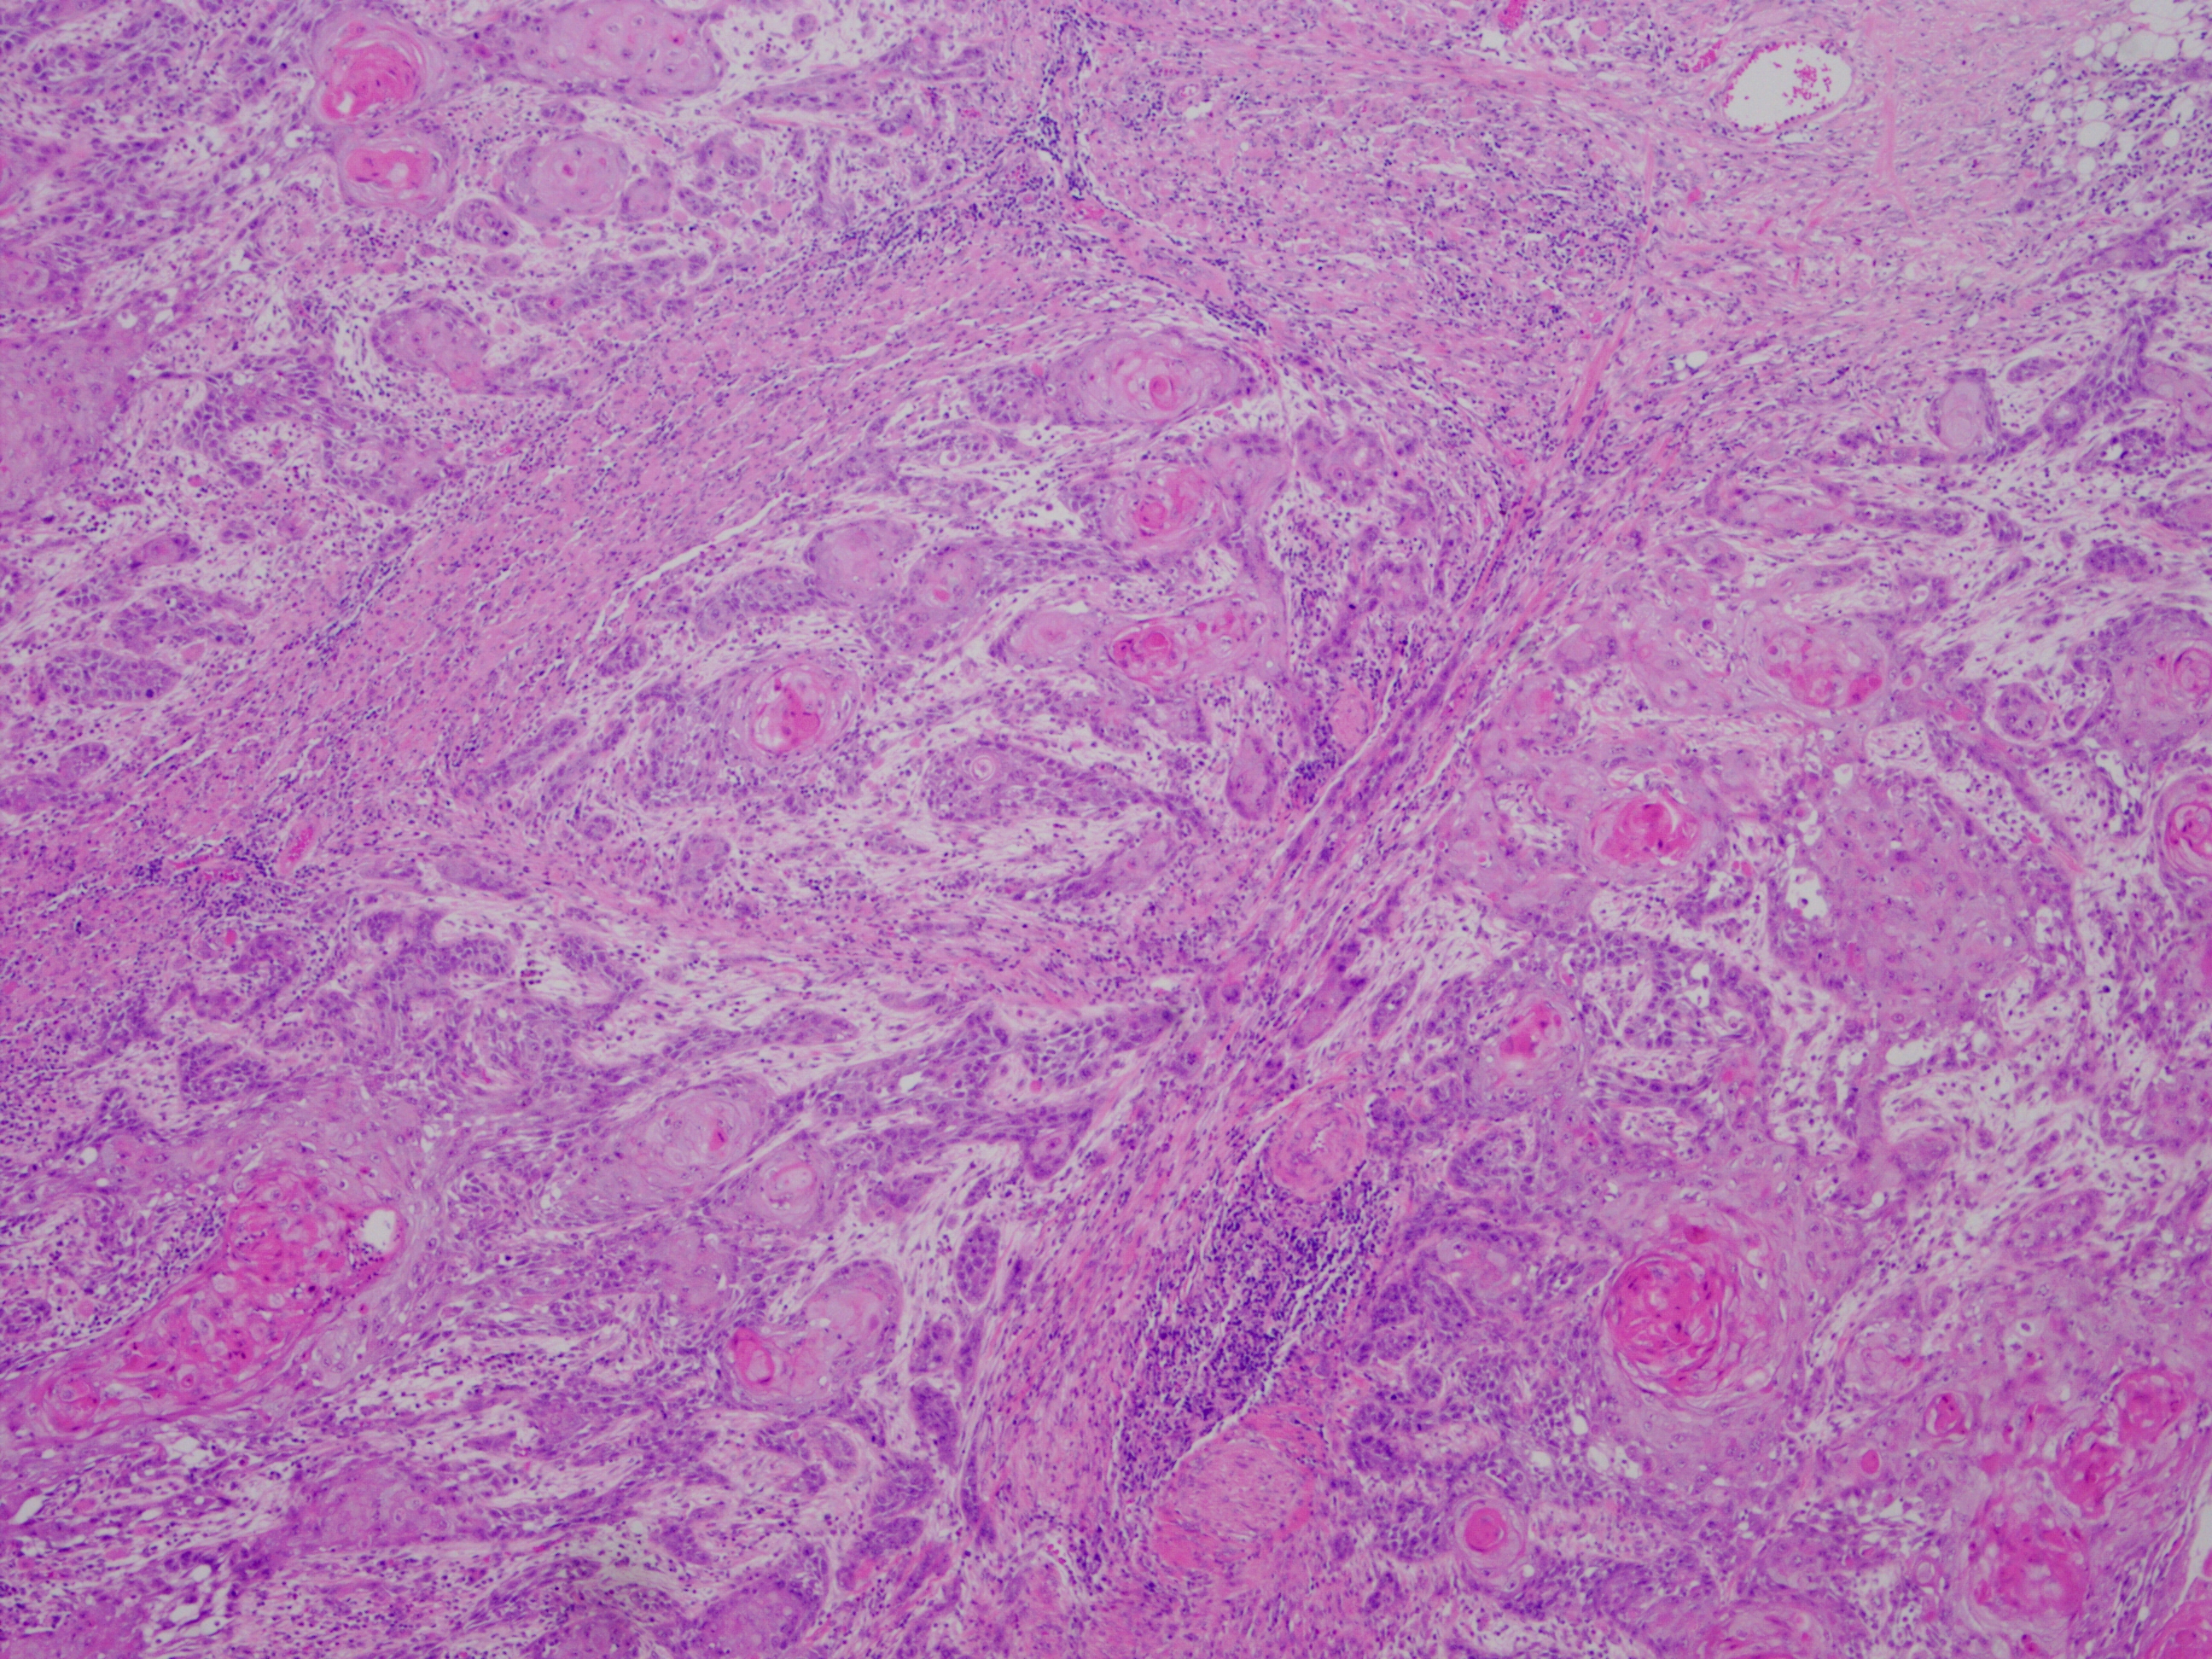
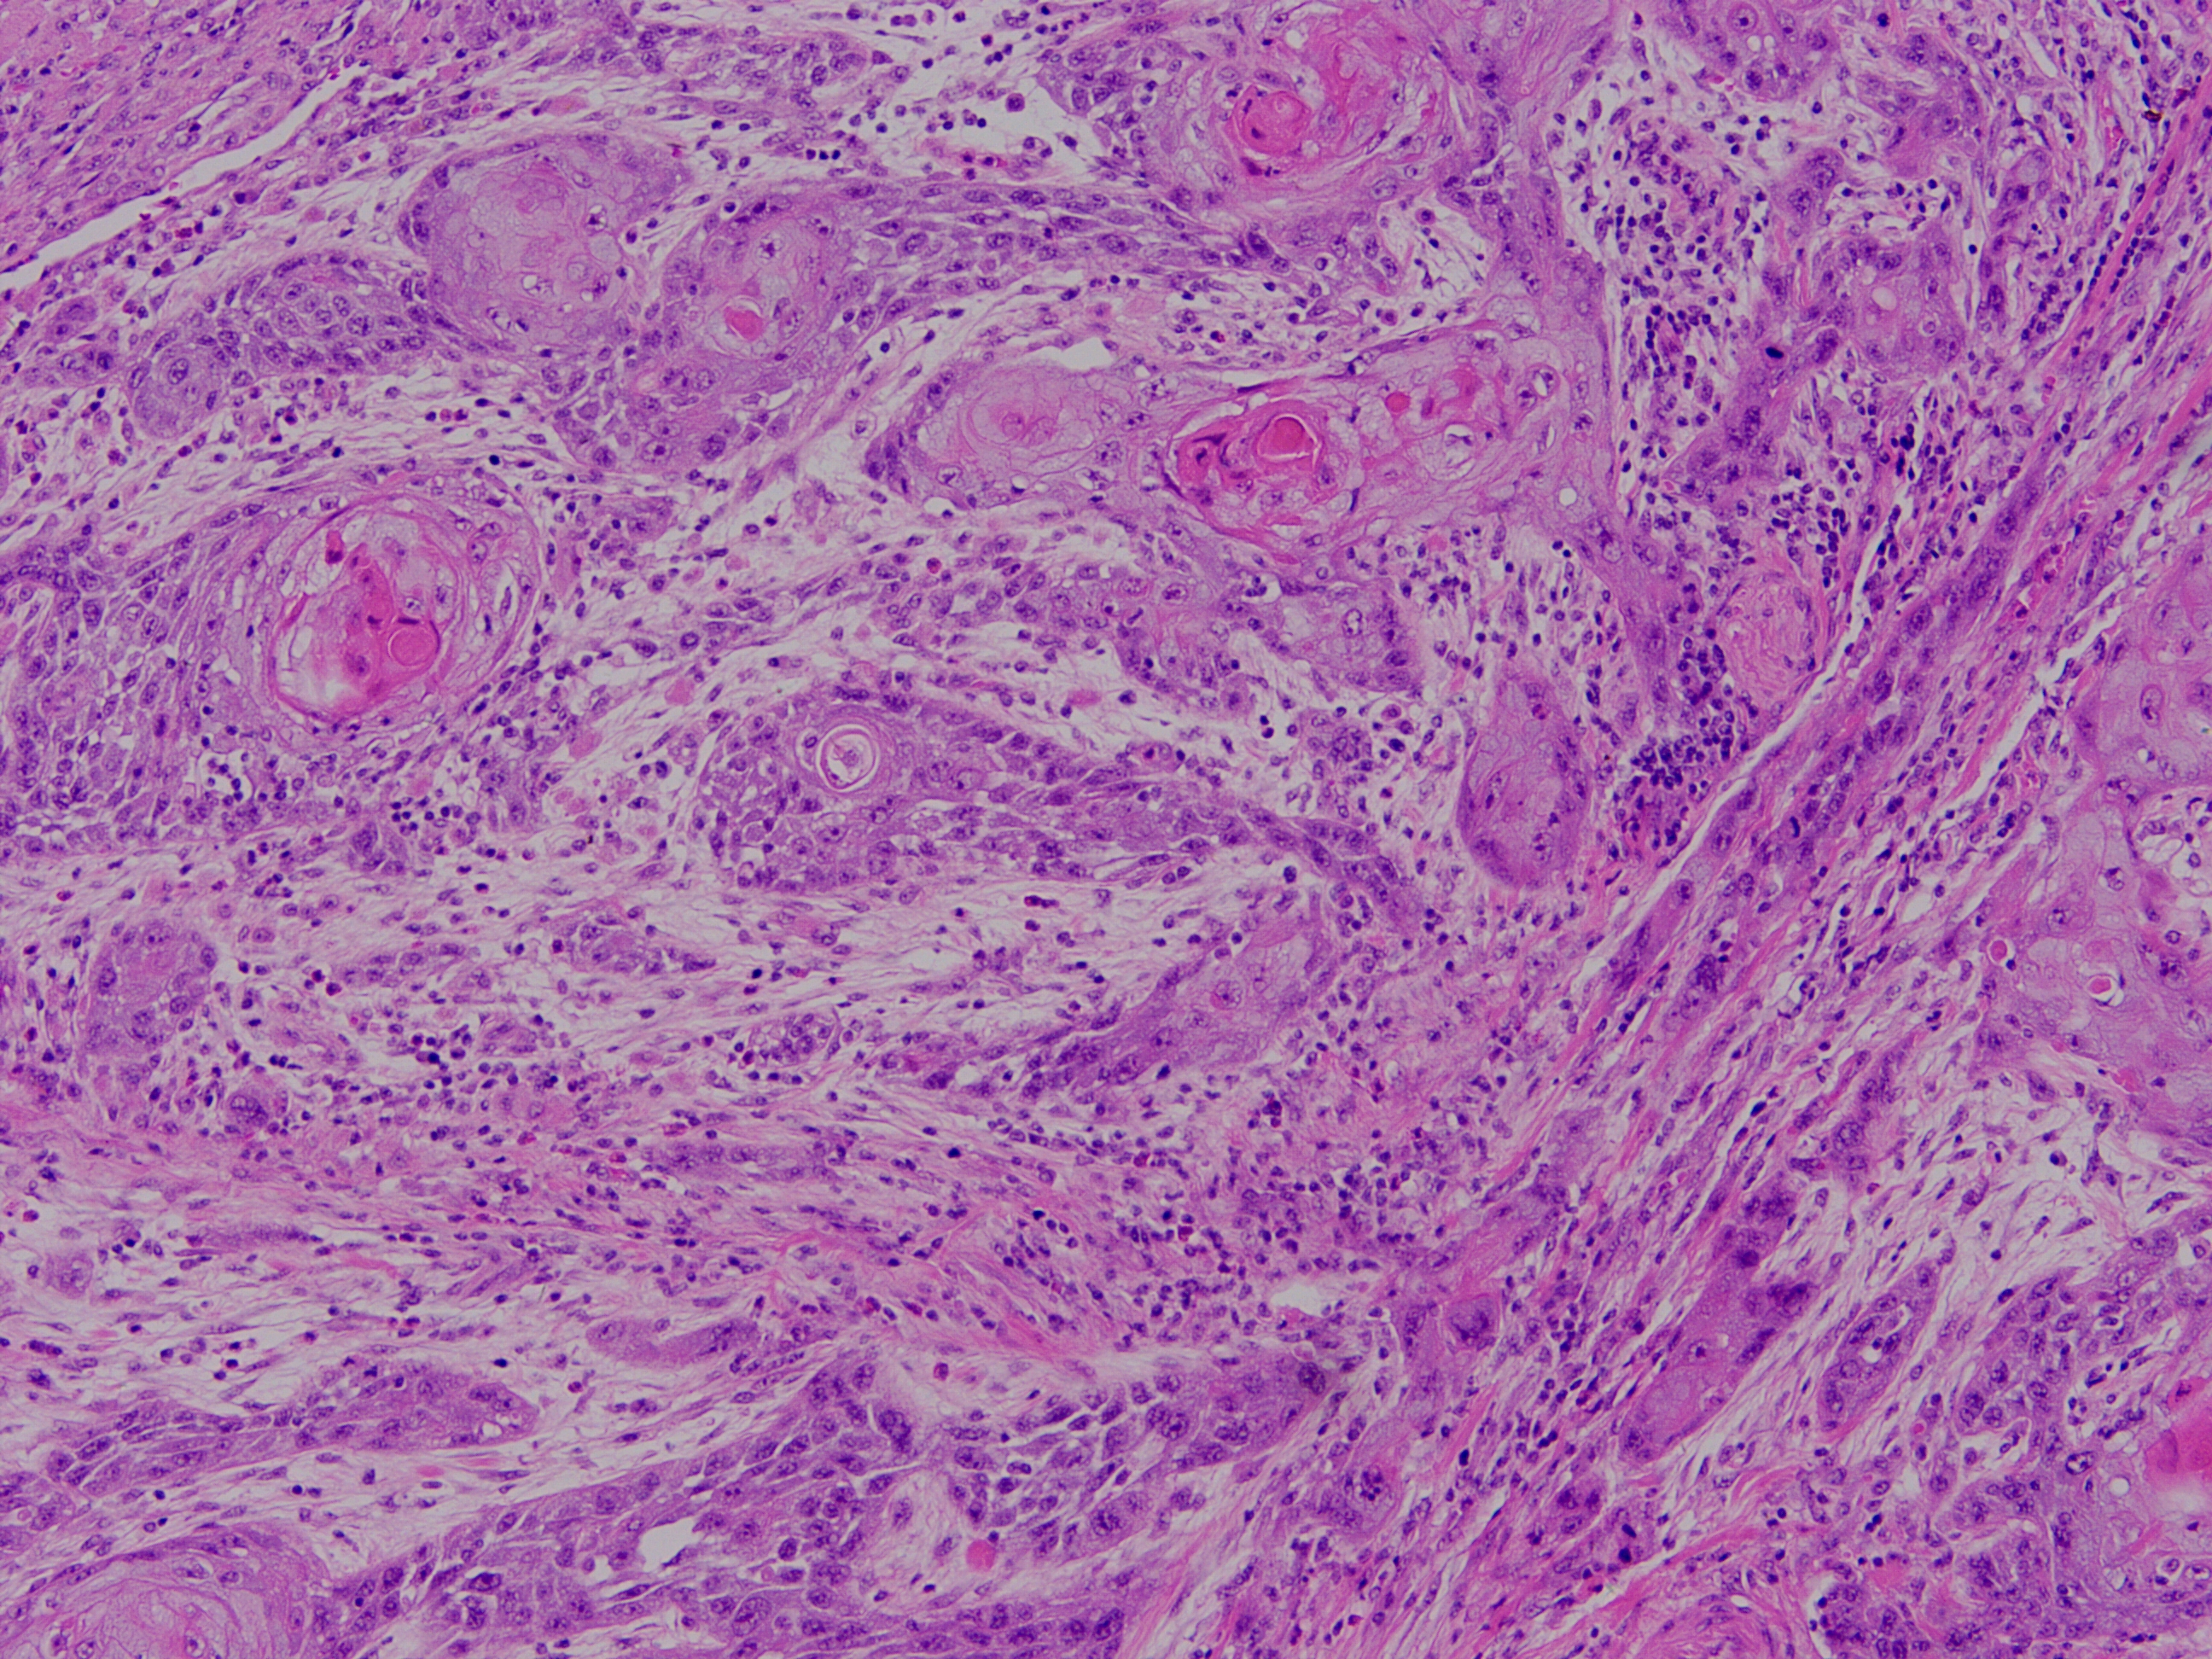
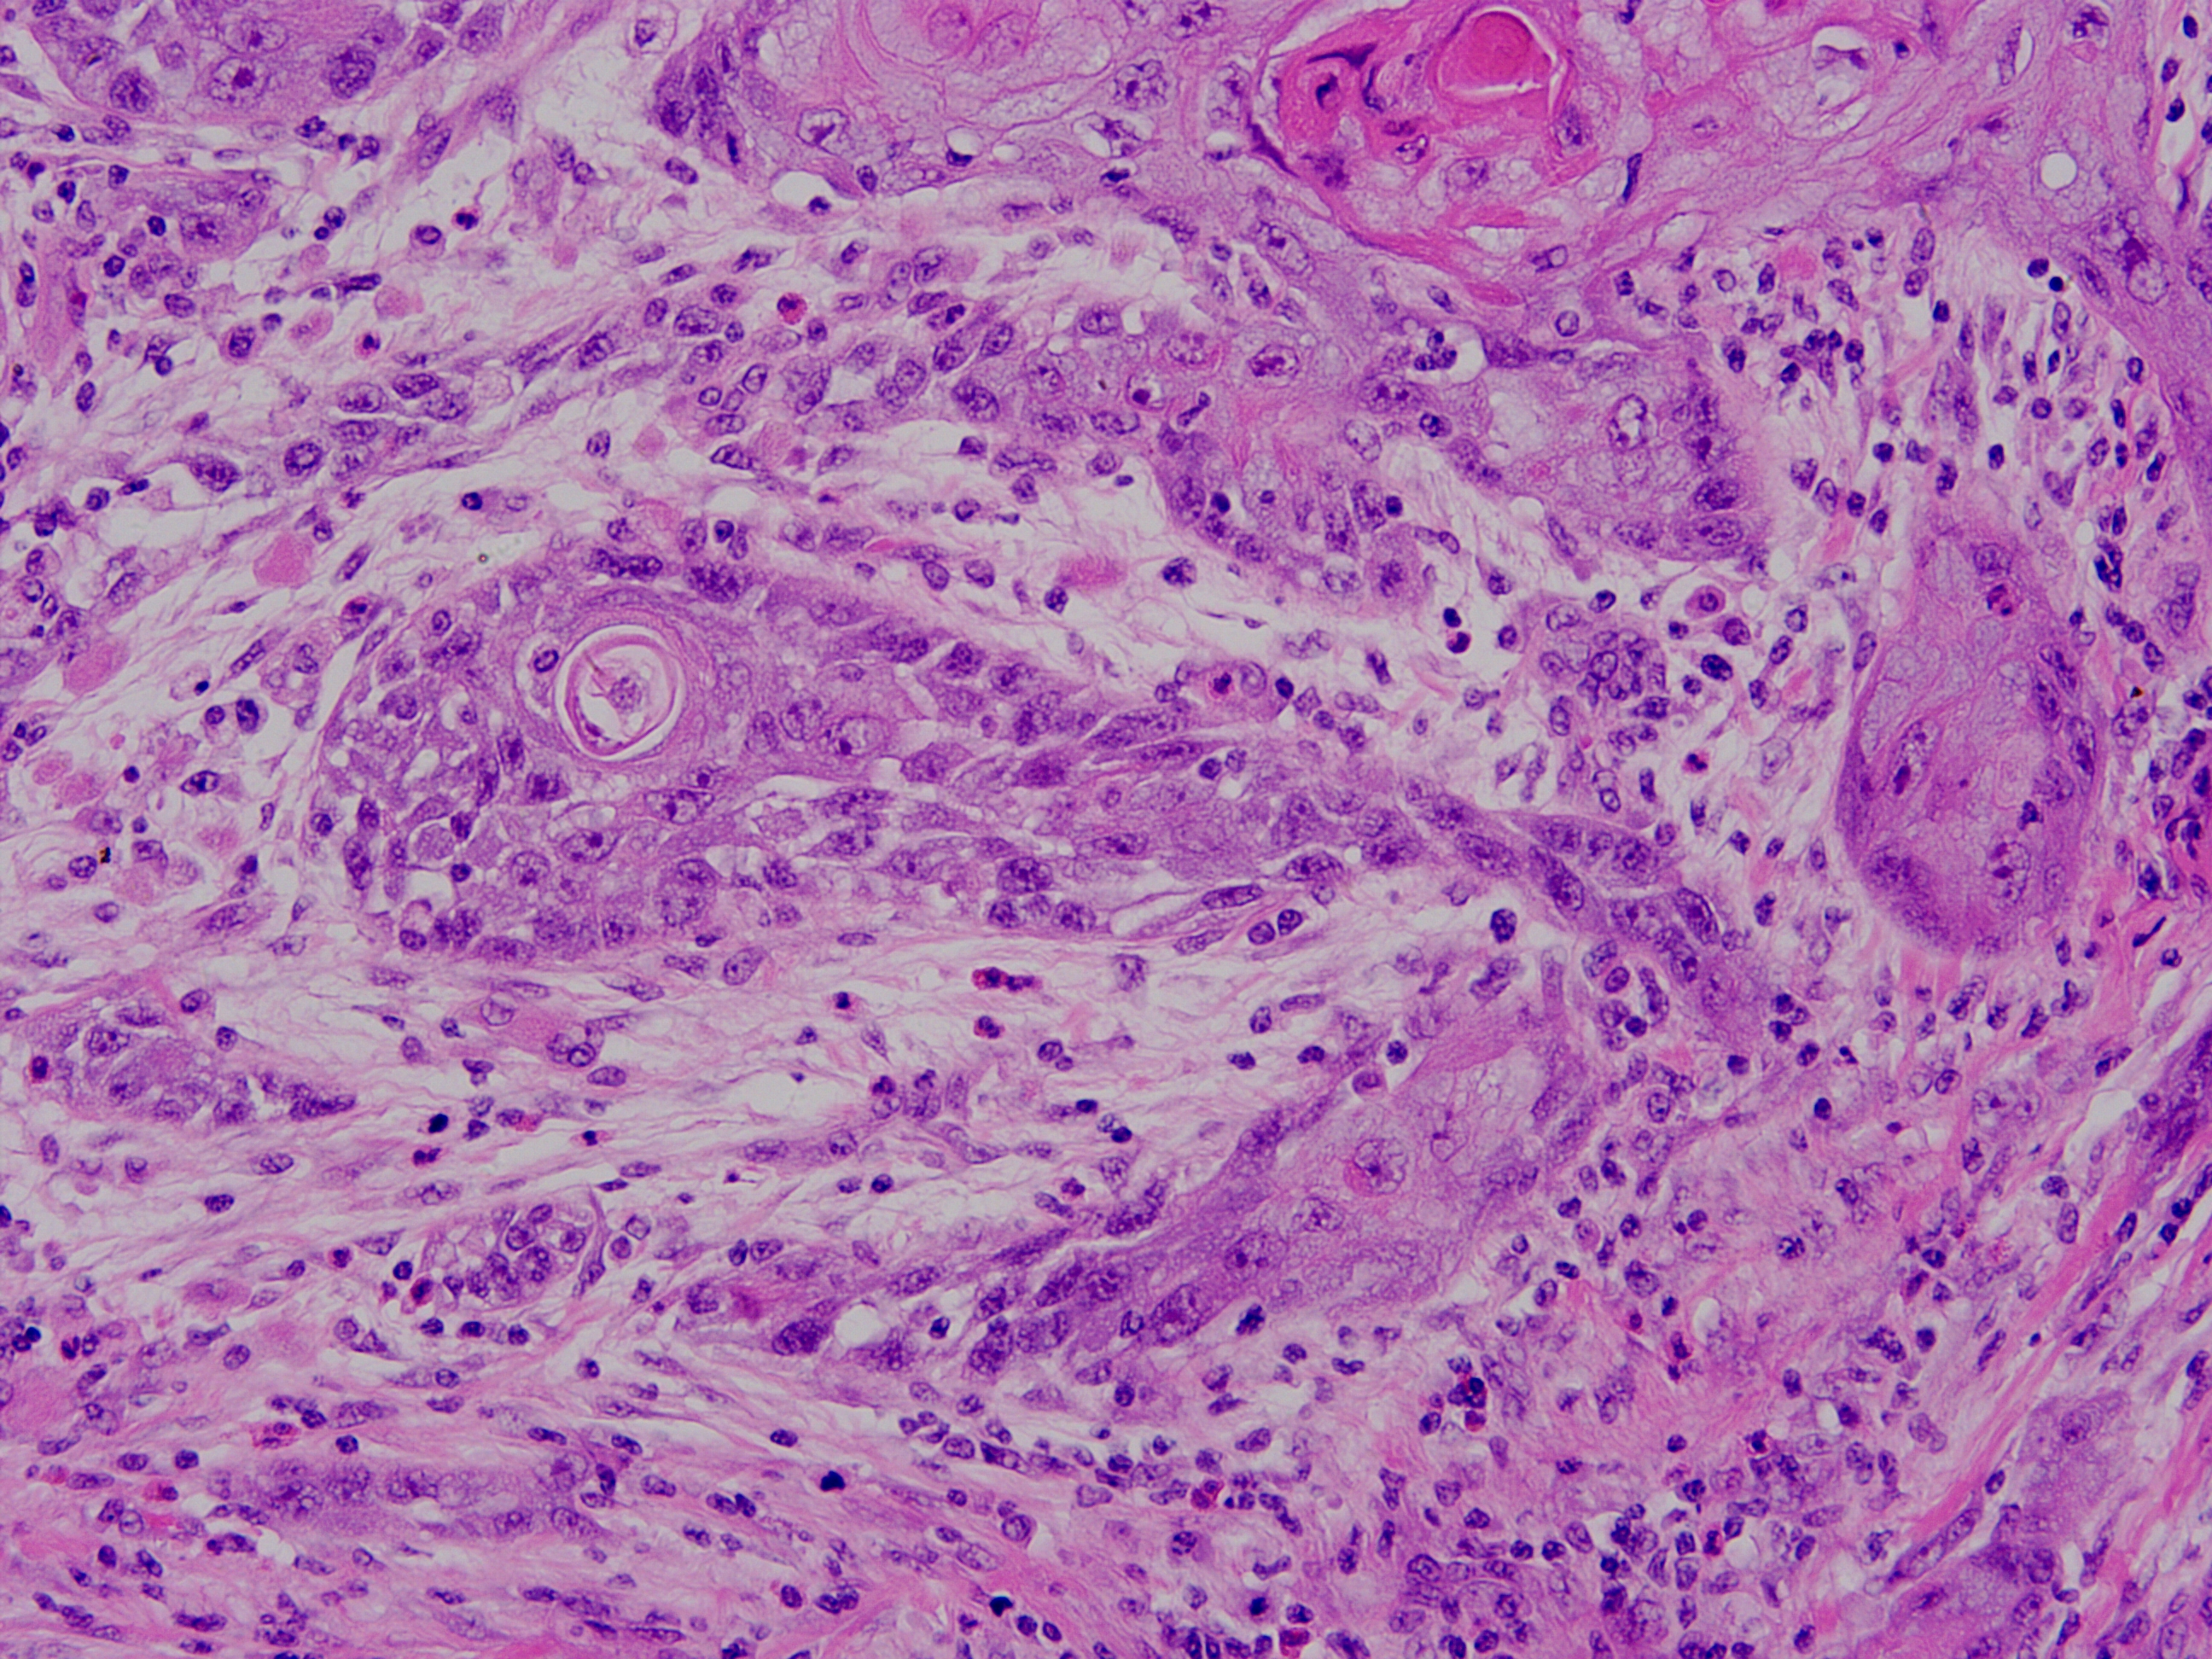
H&E-stained tissue from a patient who had surgery for a lesion of the gingiva or jaw. The photos show the center of the lesion at ×40, ×100 and ×200, in that order.
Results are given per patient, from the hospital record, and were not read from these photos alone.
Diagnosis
Well differentiated squamous cell carcinoma (G1).
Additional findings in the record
The record also documents perineural invasion. The record does not list vascular invasion or regional lymph node metastasis. The surgical margin was recorded as negative.